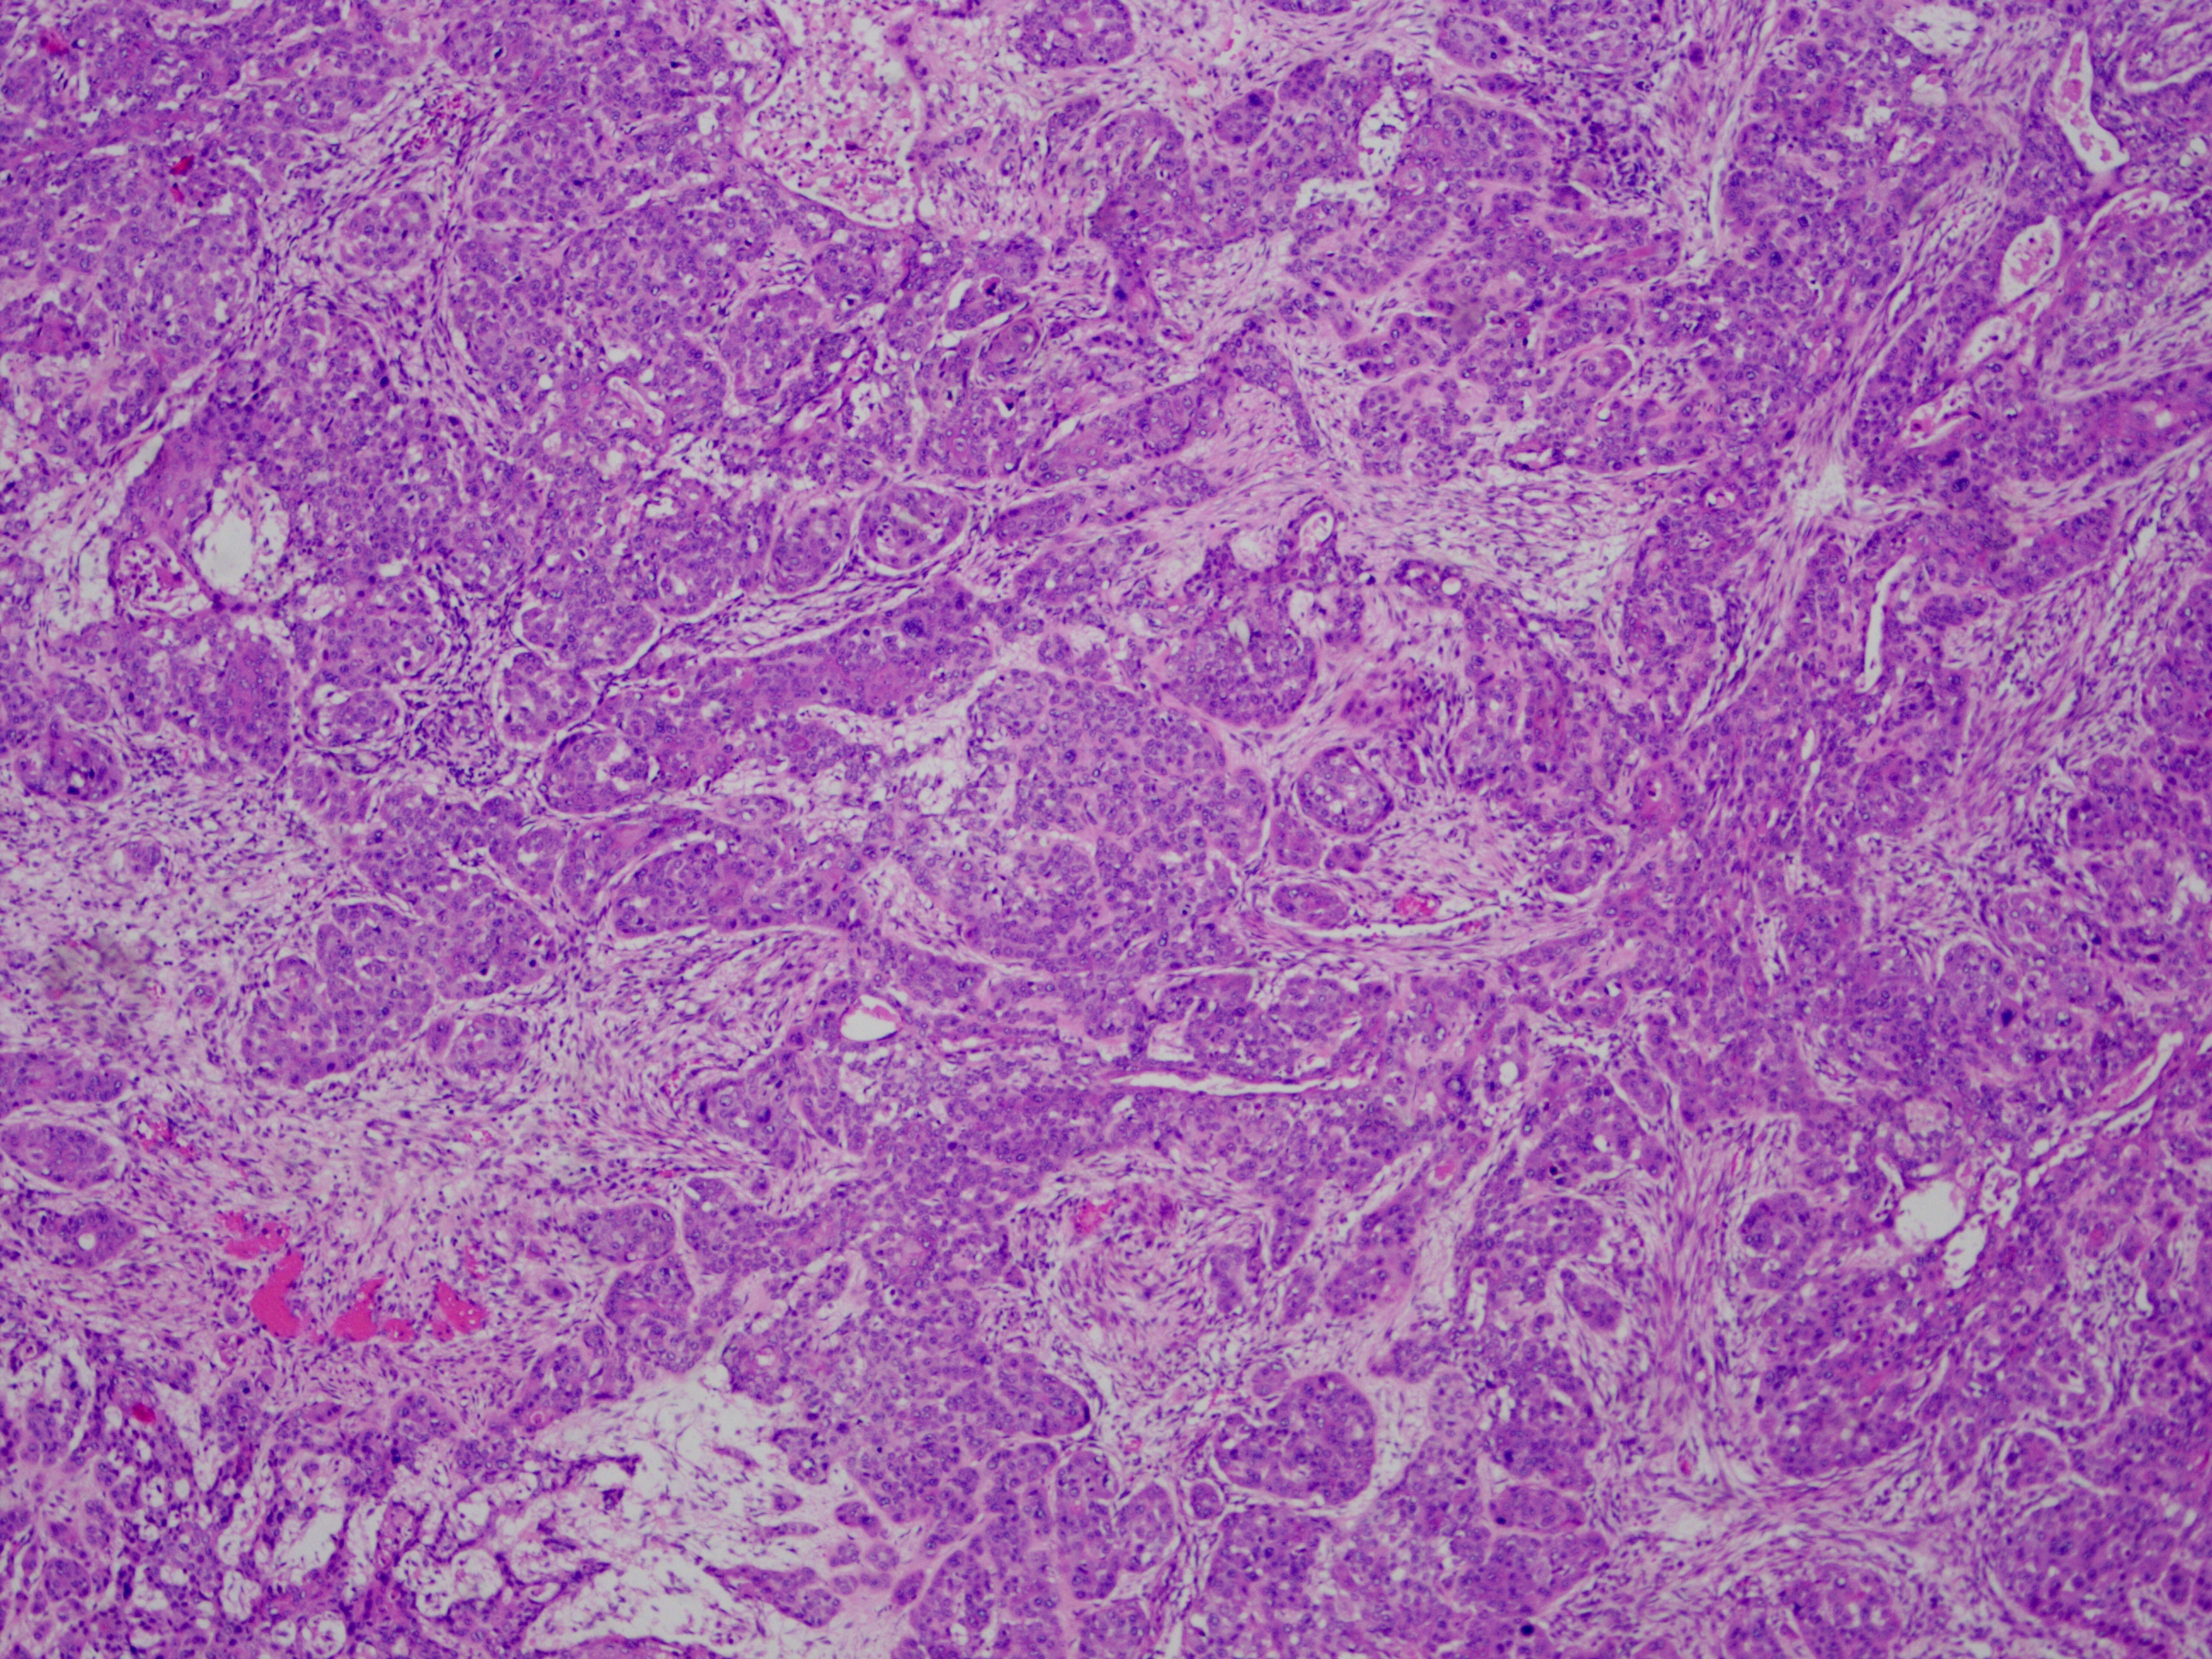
(H&E, original magnification ×40)
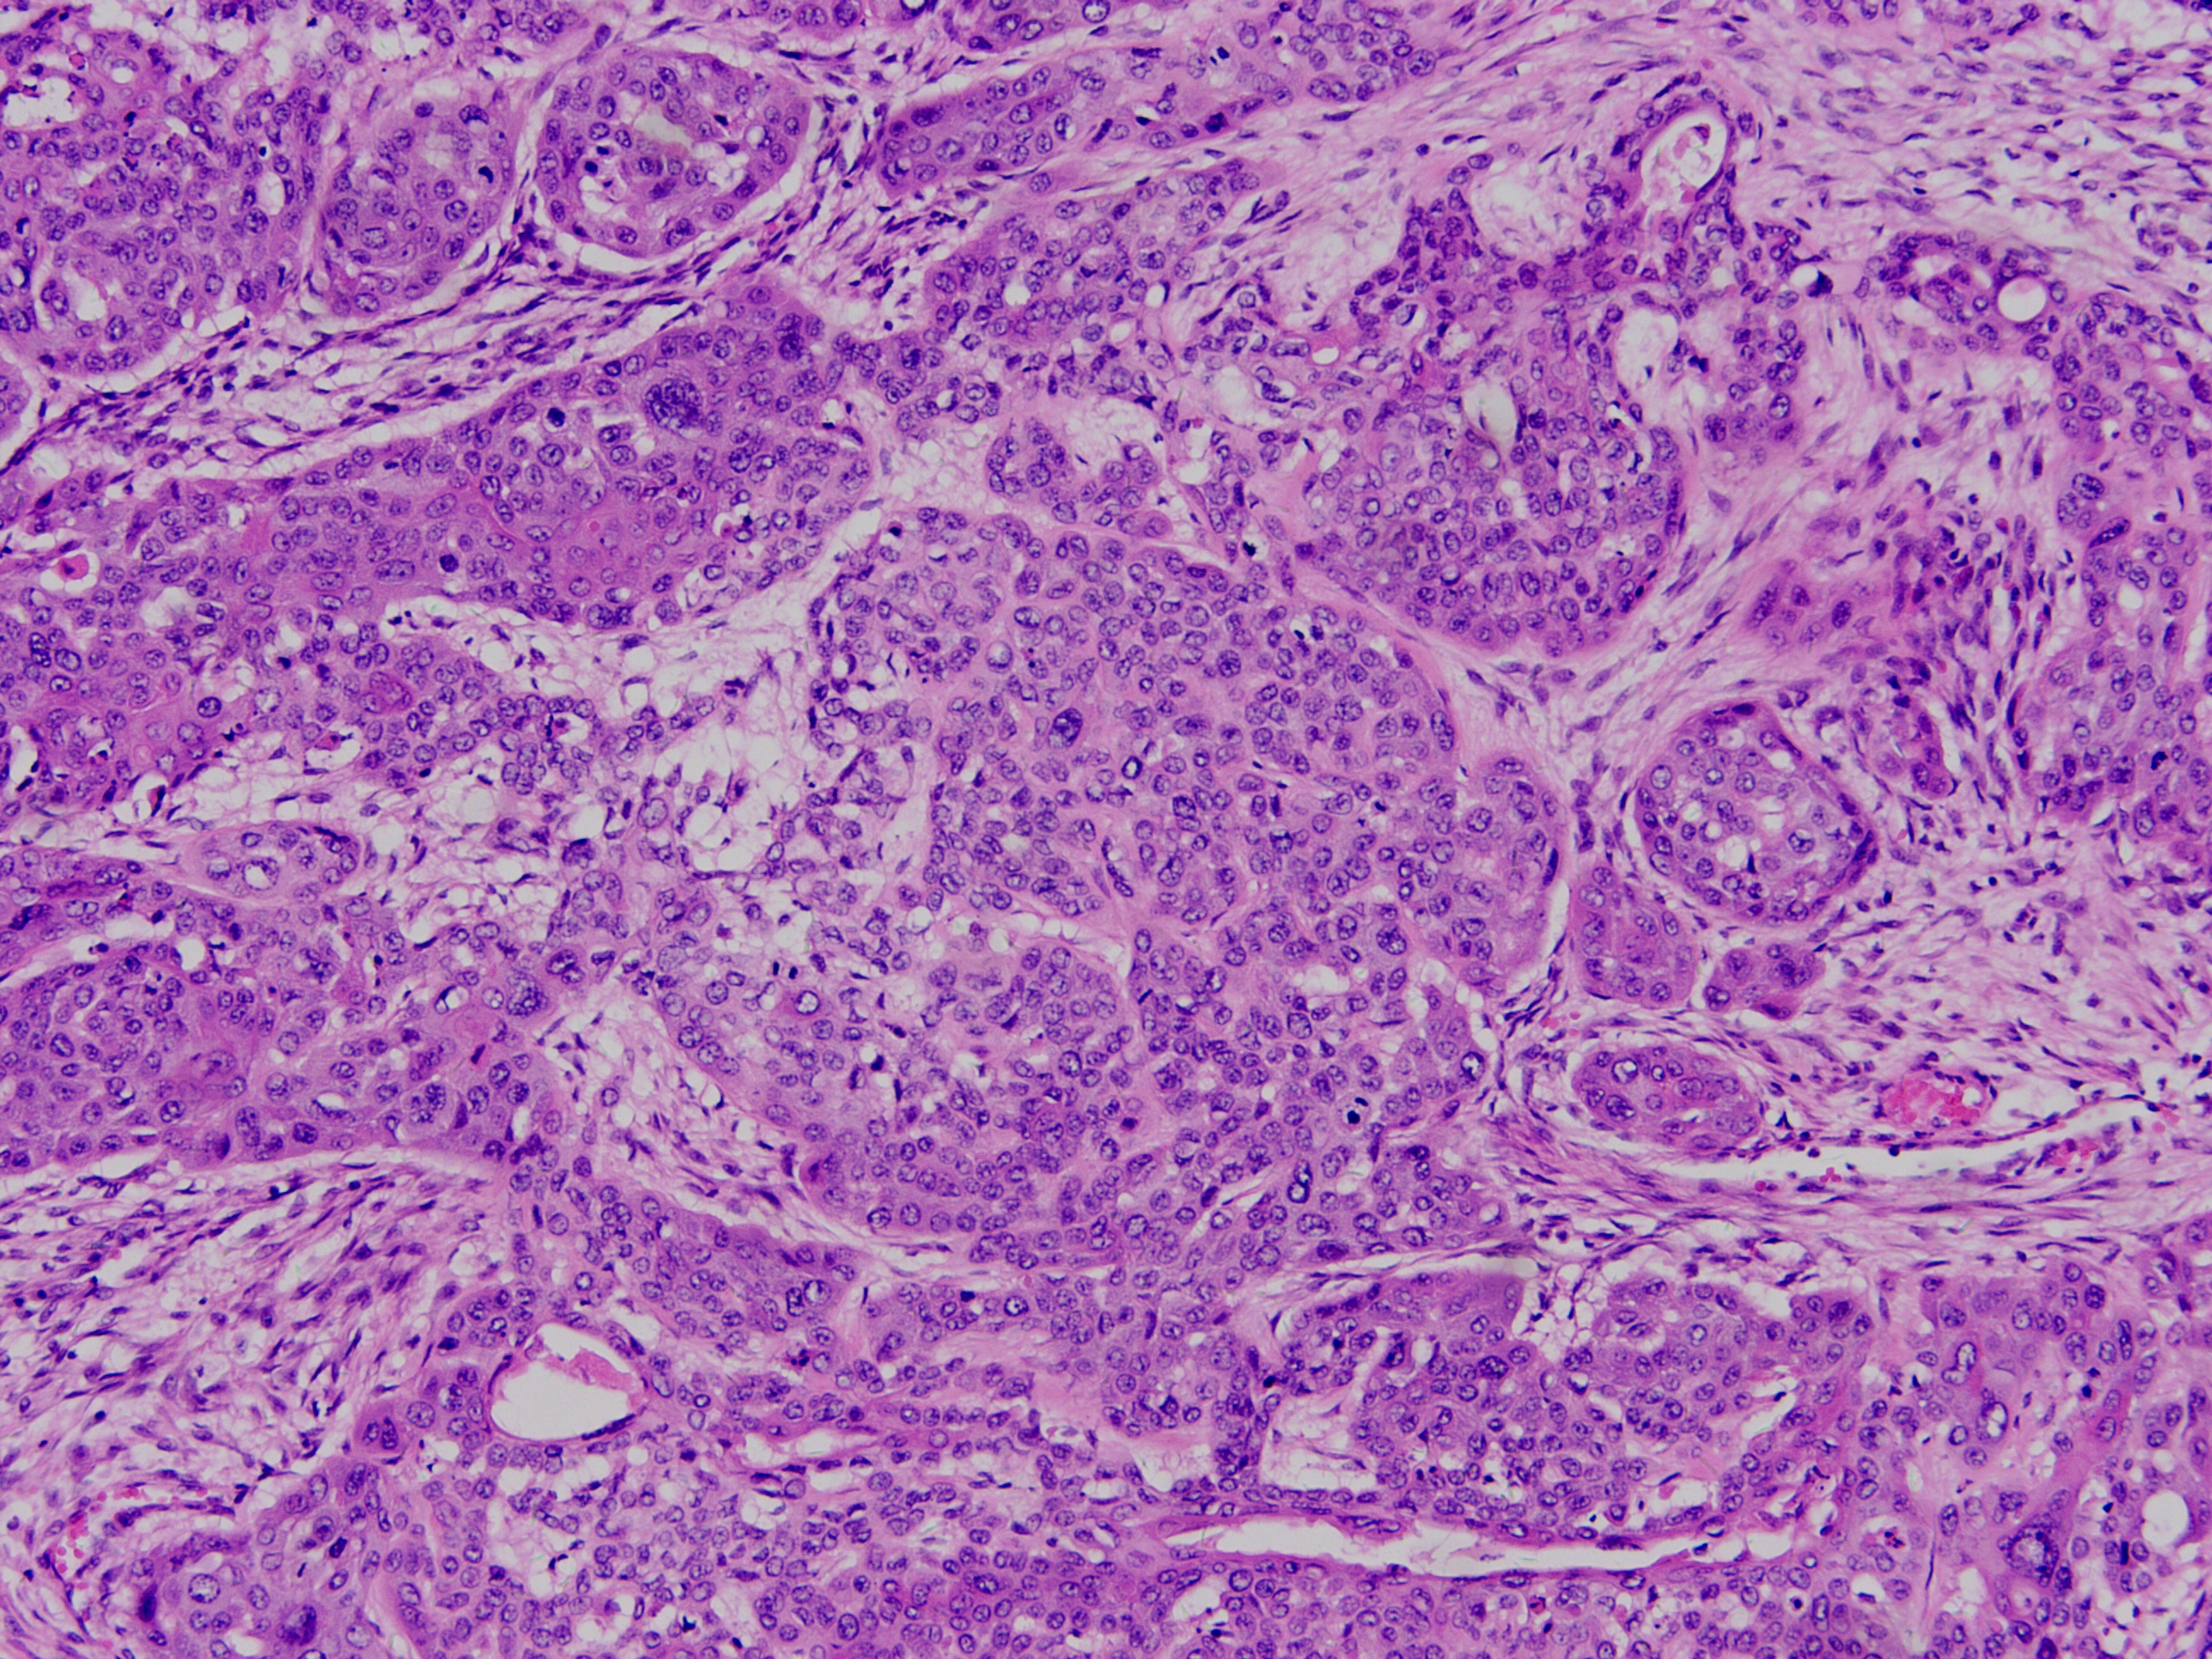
(H&E, original magnification ×100)
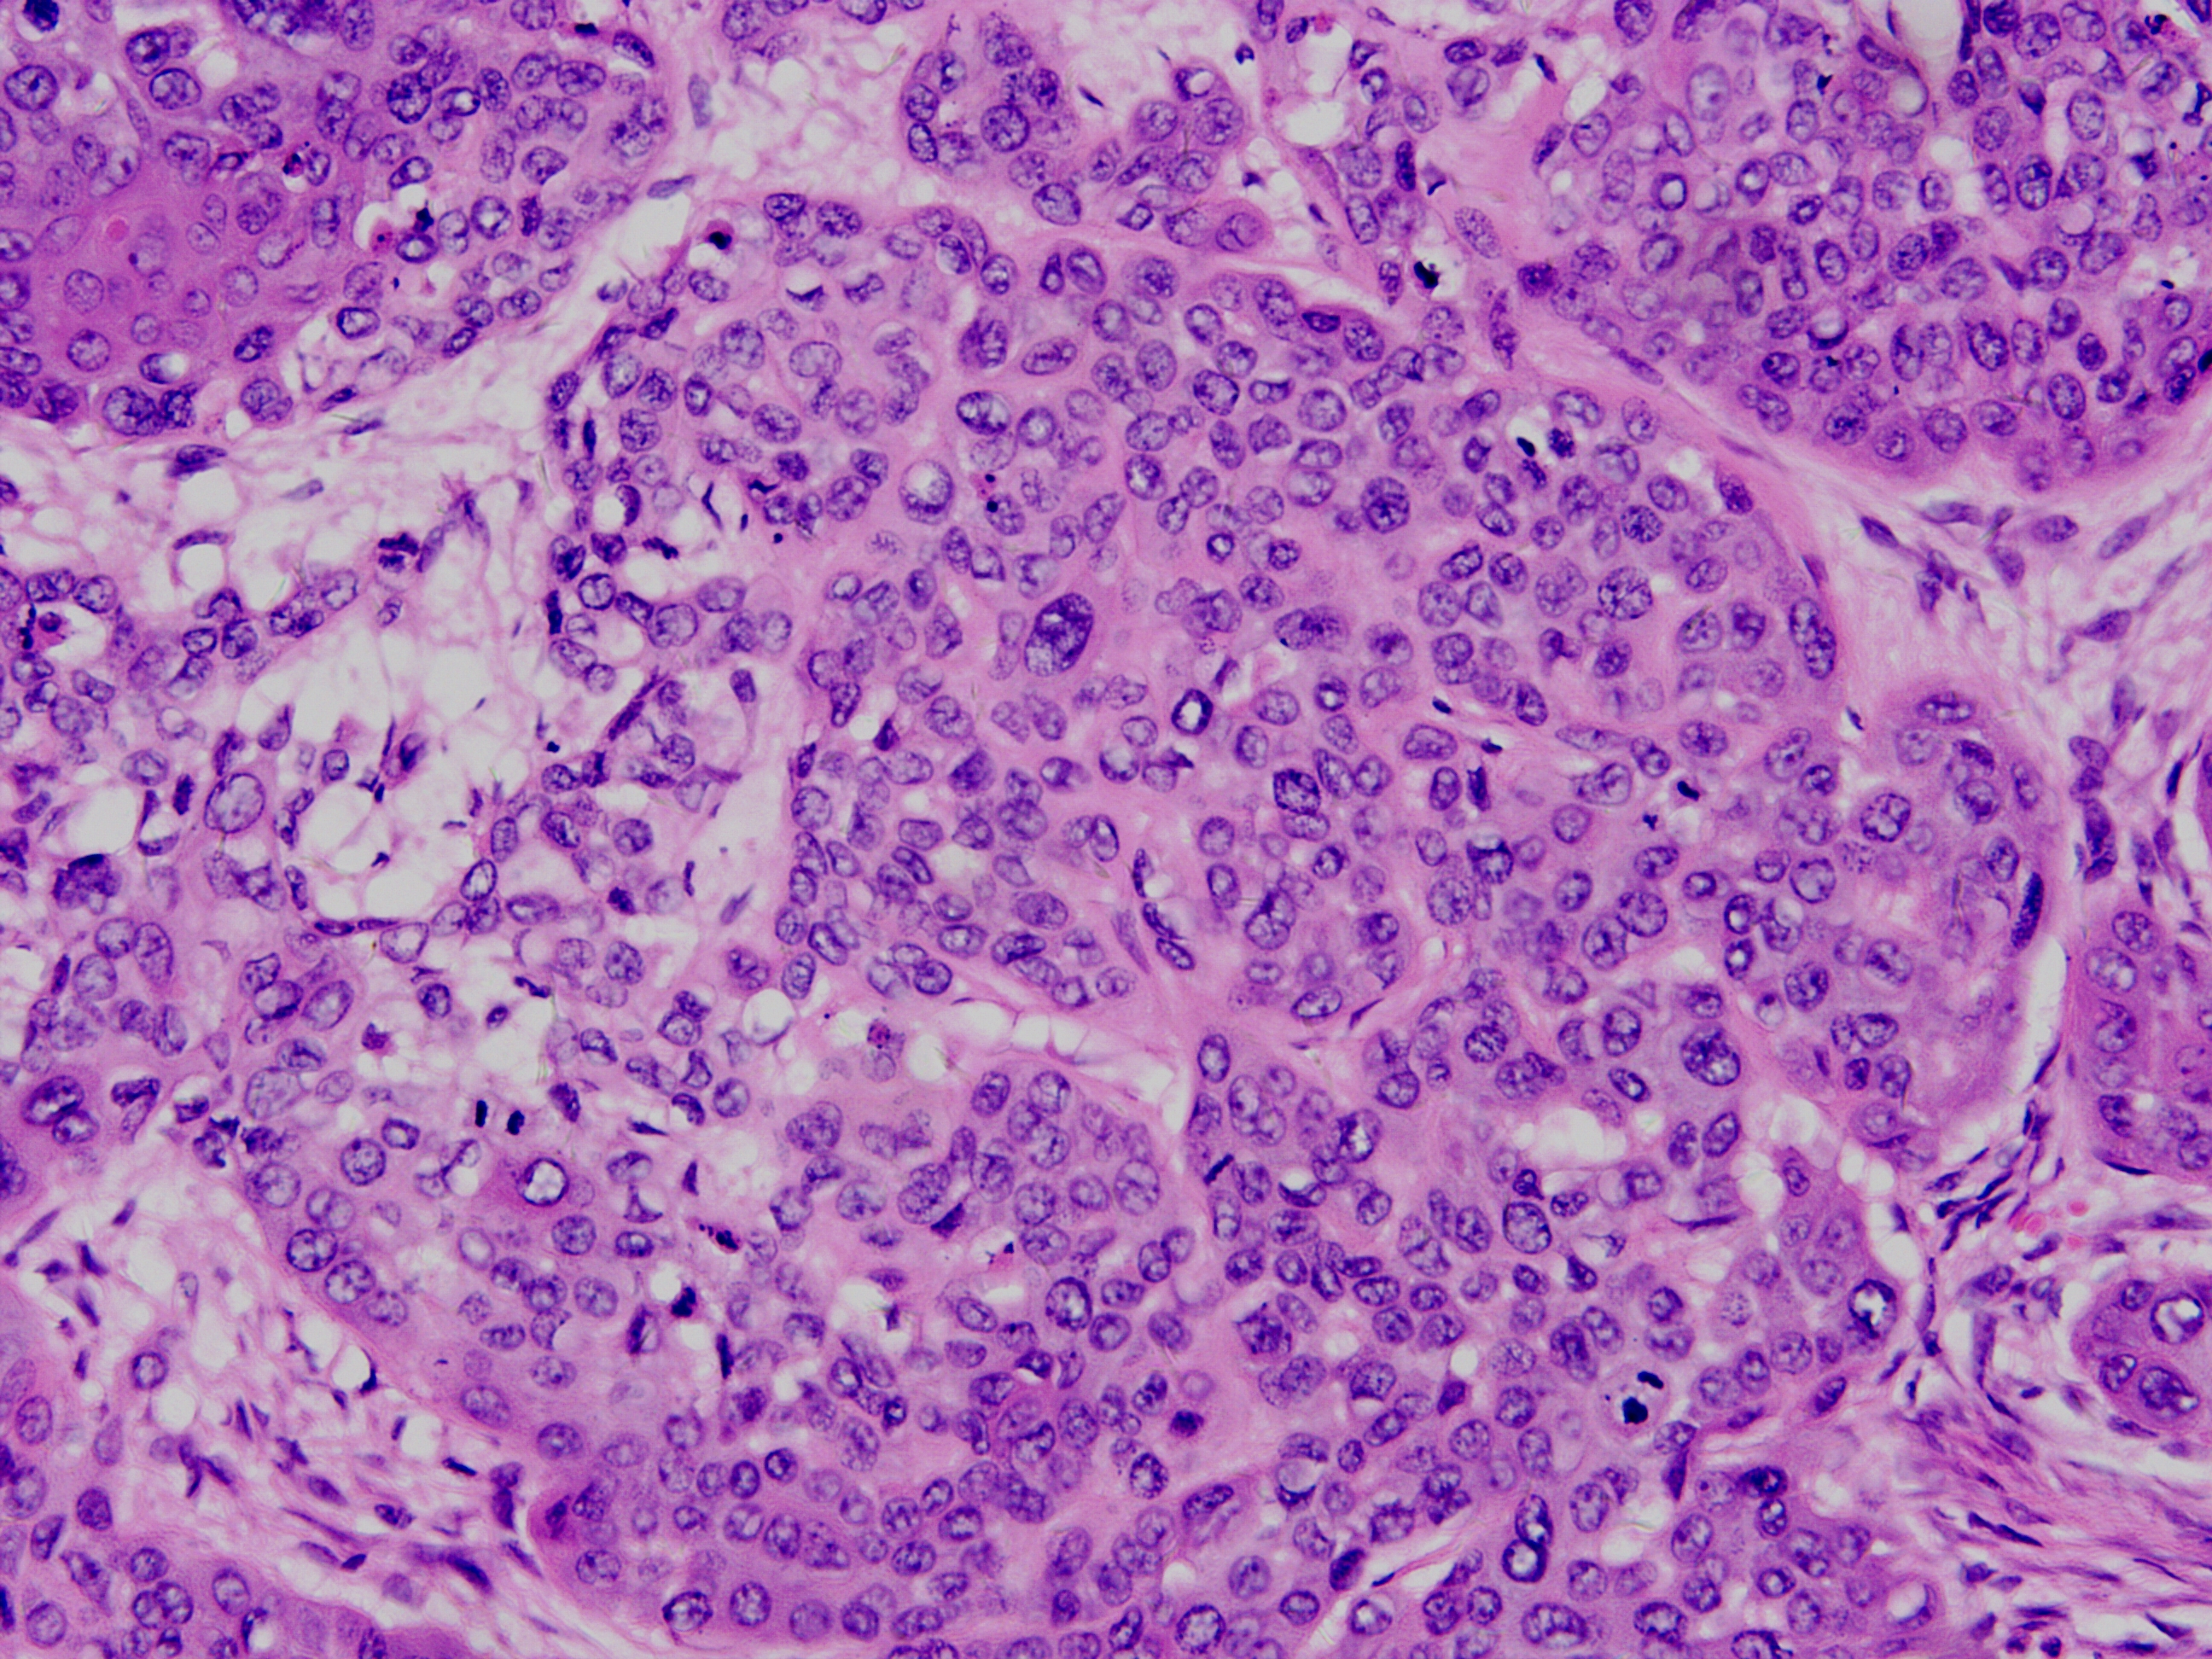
(H&E, original magnification ×200)
Three microscope photos: a lesion removed from the gingiva or jaw, stained with H&E, showing the core of the tumor.
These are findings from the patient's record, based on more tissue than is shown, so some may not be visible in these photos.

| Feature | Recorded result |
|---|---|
| Diagnosis | squamous cell carcinoma |
| Differentiation | poorly differentiated |
| Perineural invasion (PNI) | not recorded |
| Intravascular tumor emboli | not recorded |
| Regional lymph node metastasis | not recorded |
| Resection margin | negative |